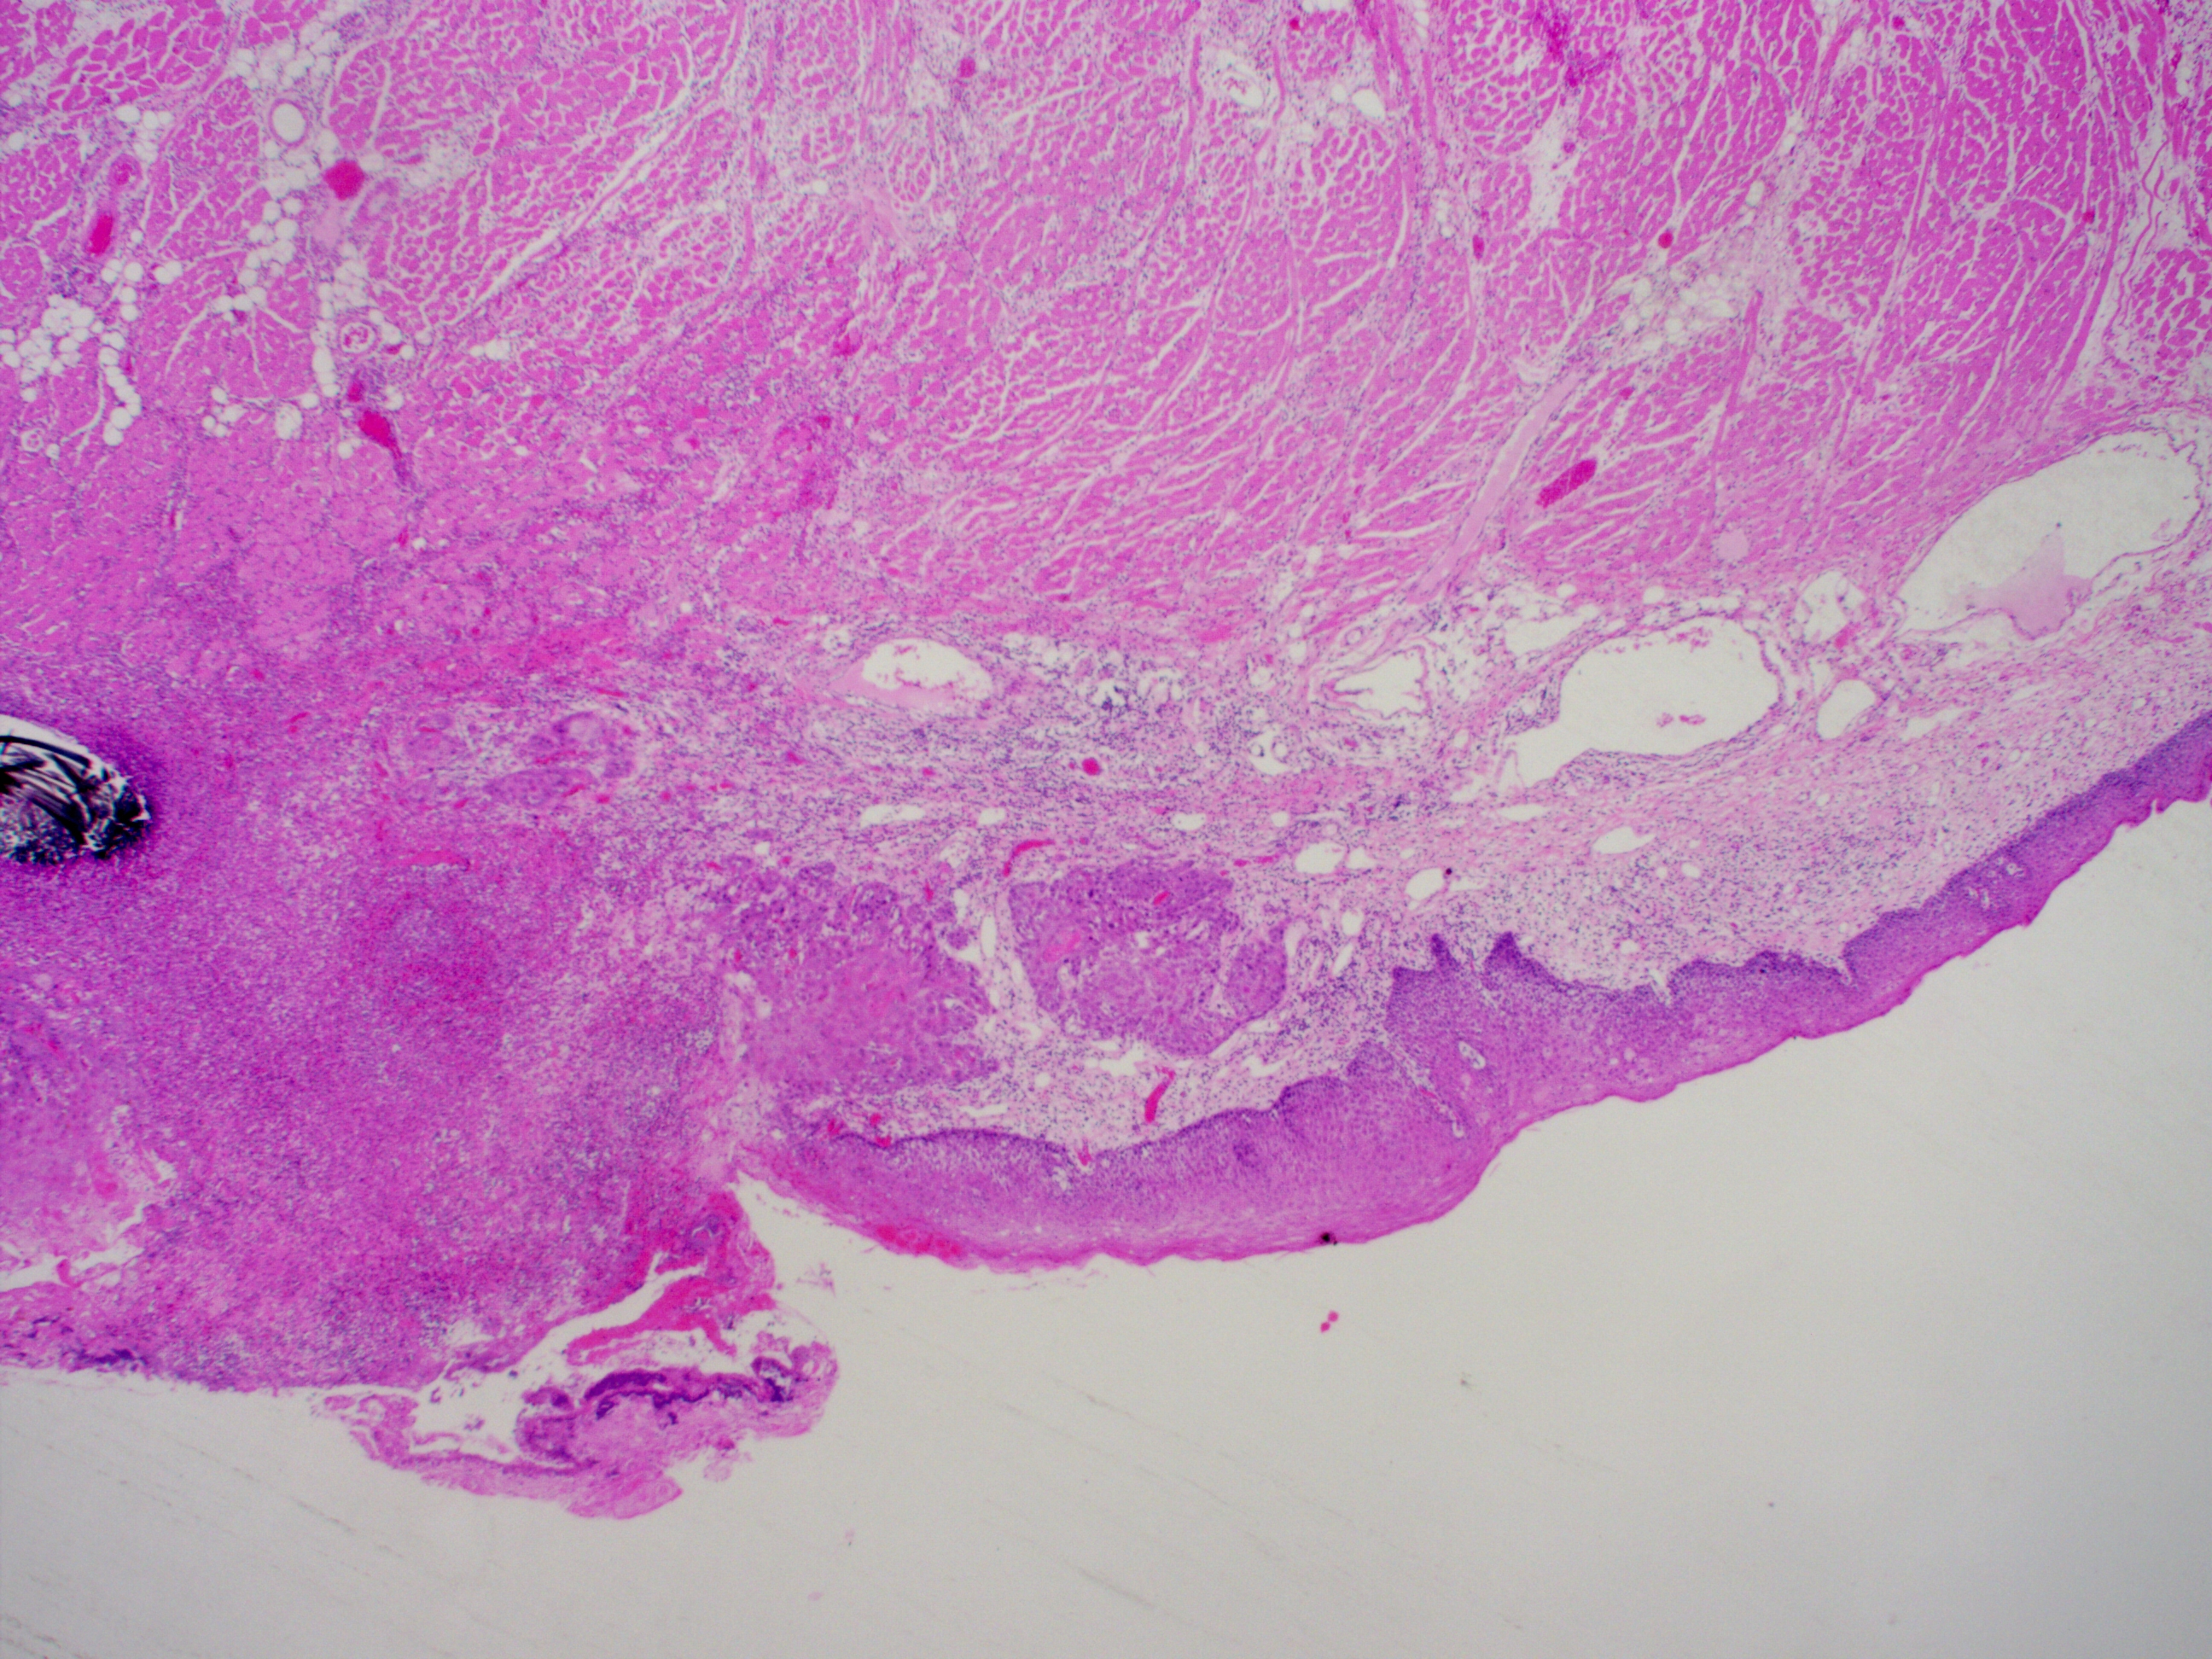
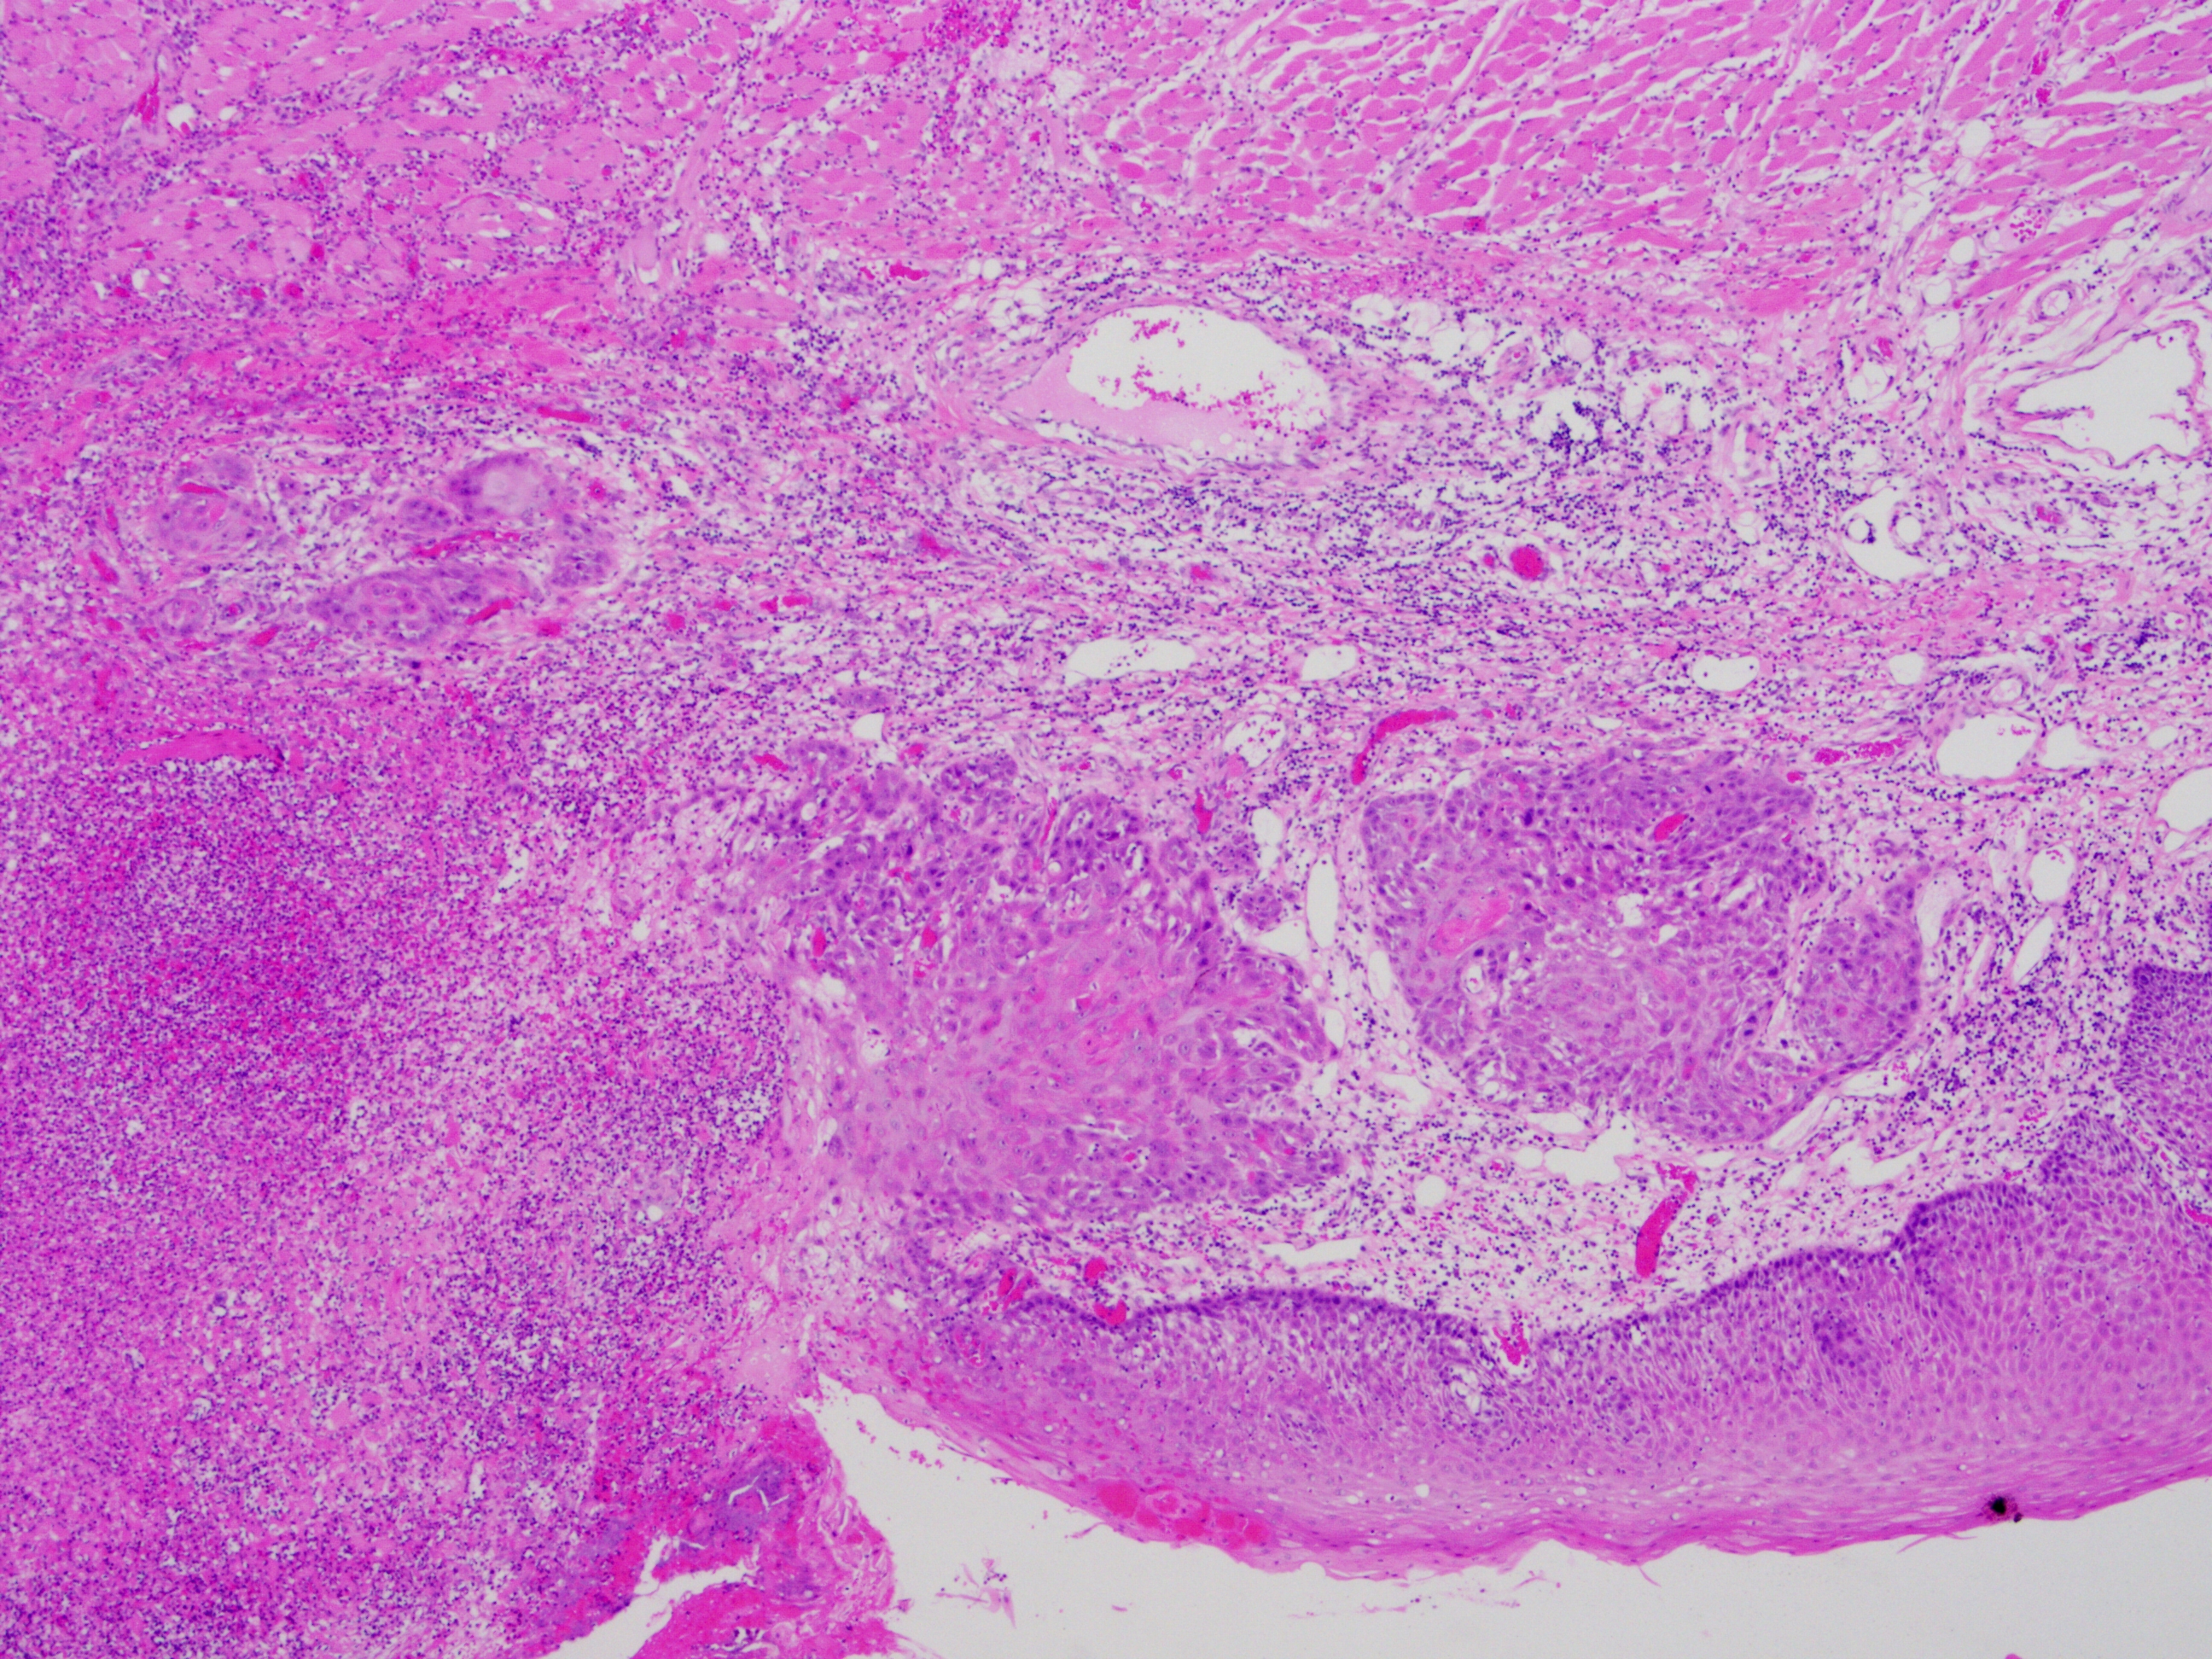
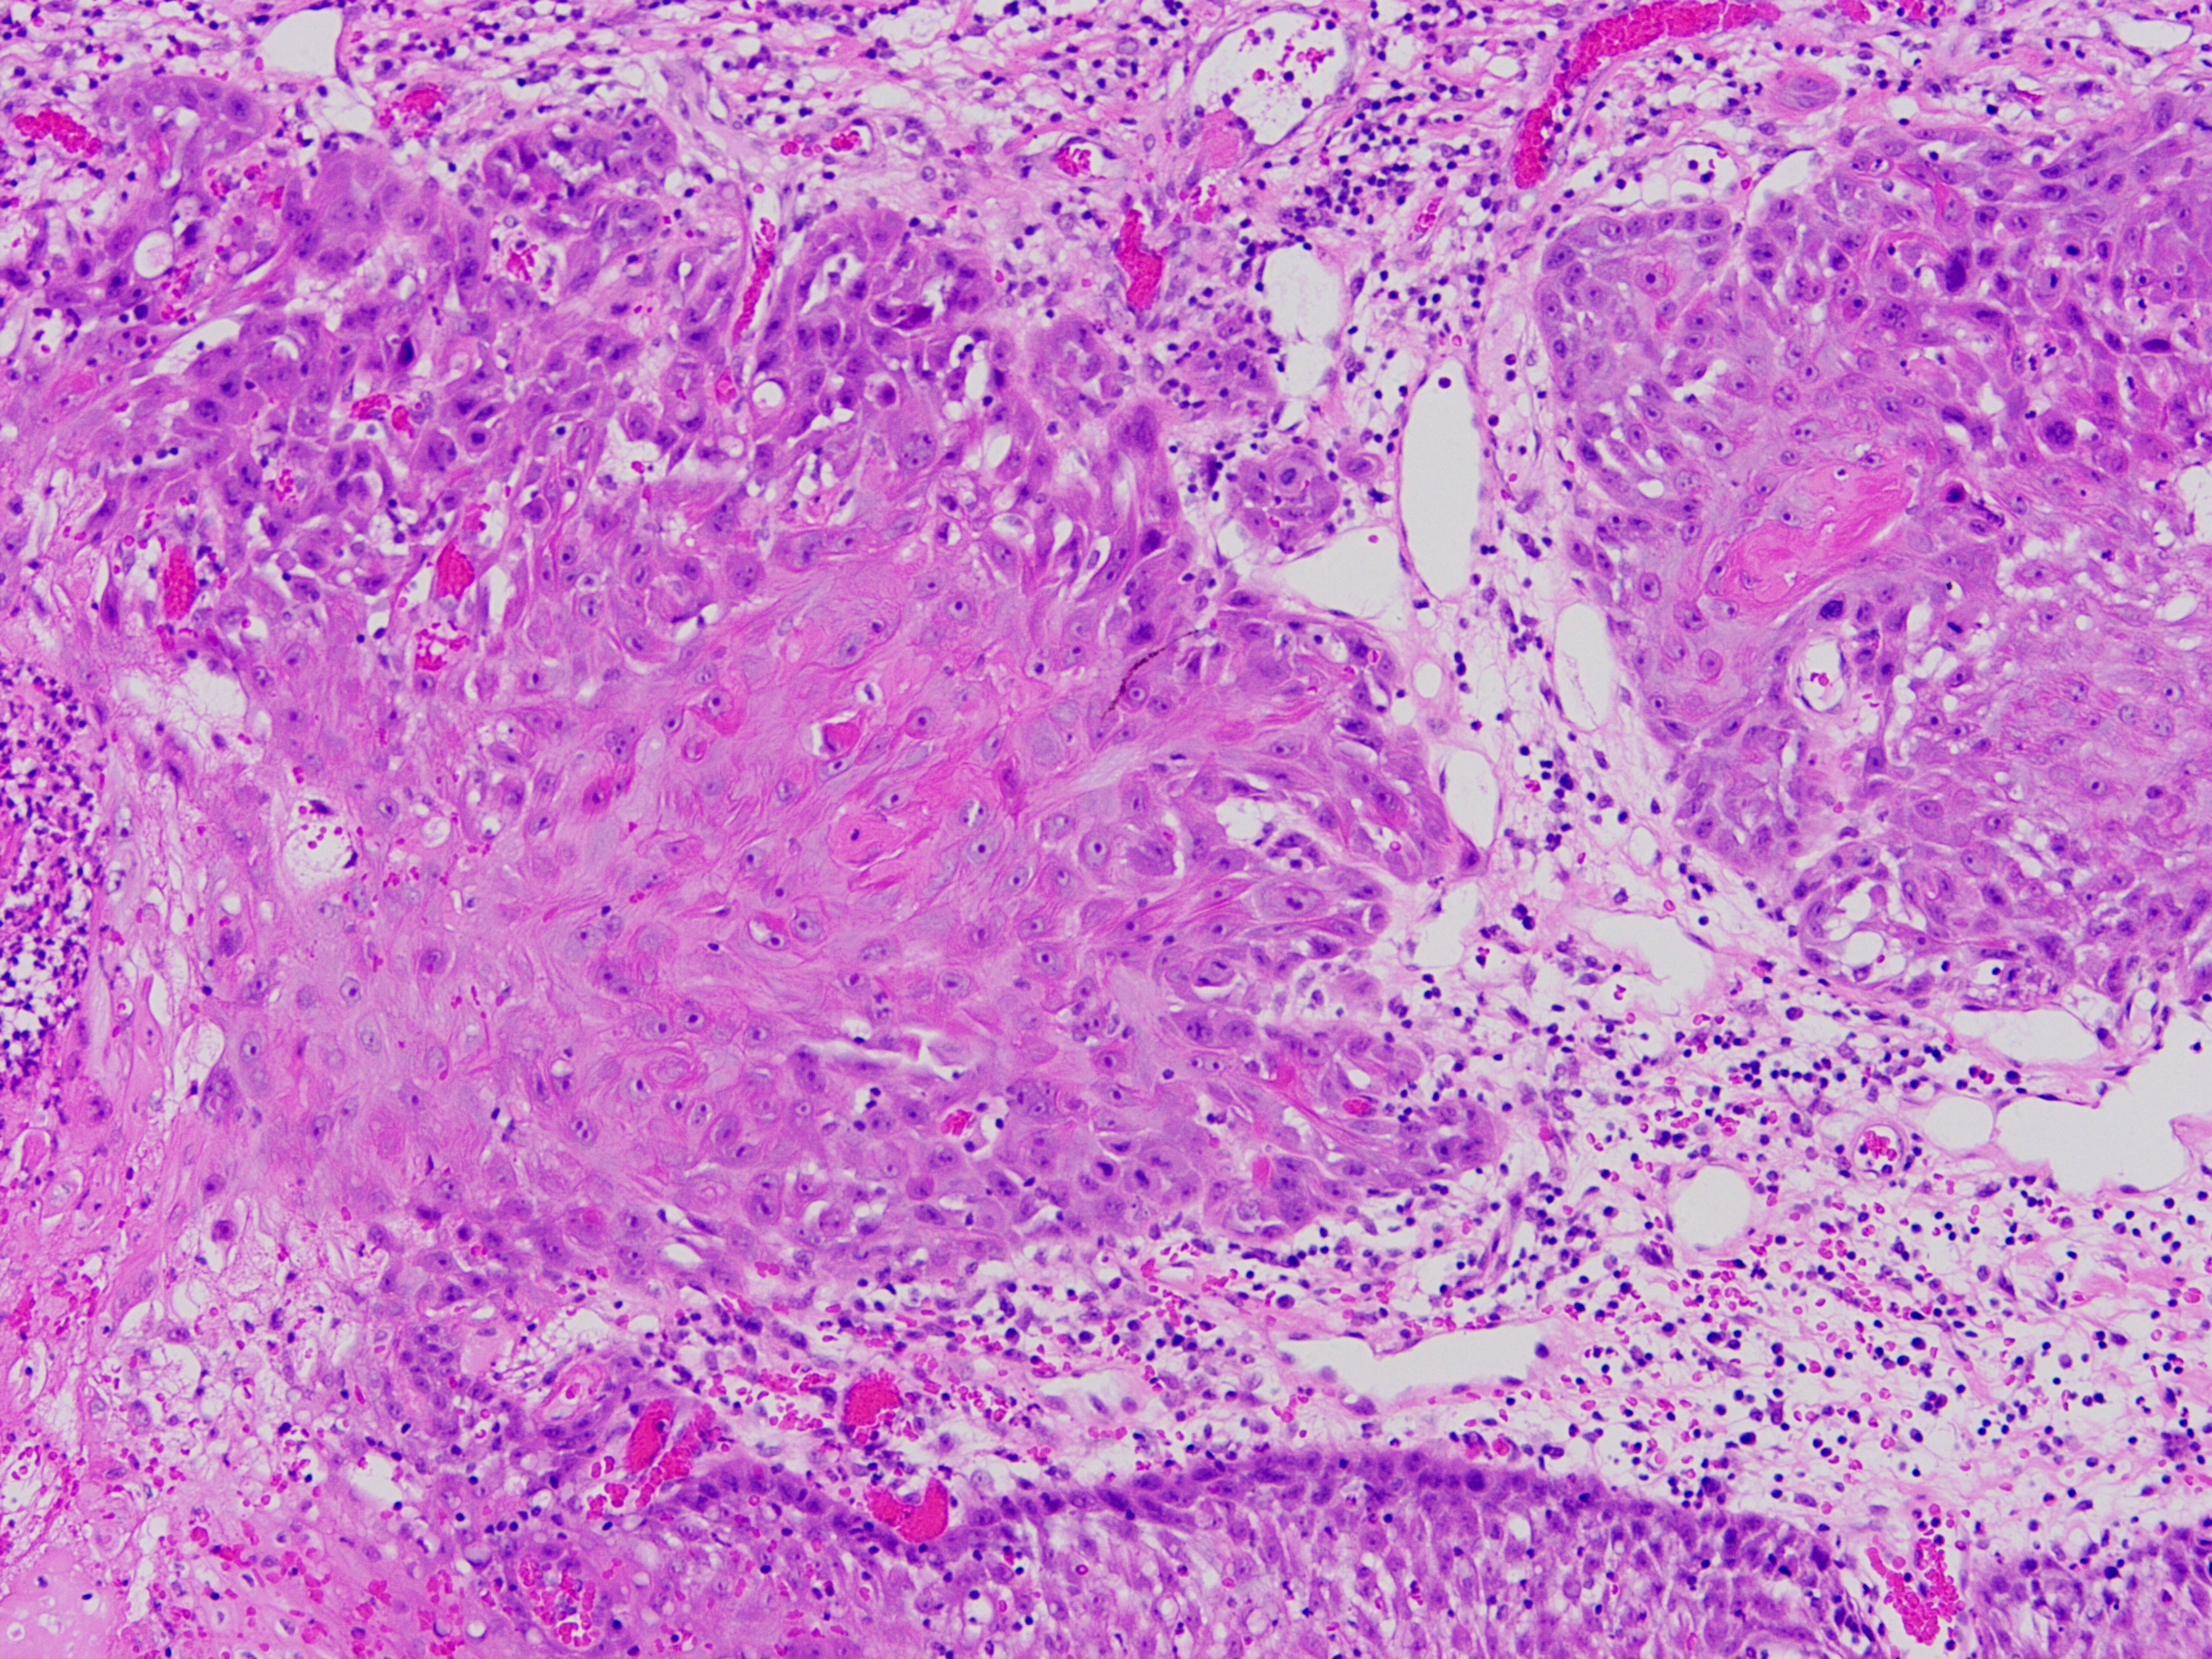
Paraffin section from the tongue, H&E: three microscope photos from the lesion with objectives of 2×, 4× and 10×, in that order.
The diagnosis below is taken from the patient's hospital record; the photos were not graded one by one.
Diagnosis: squamous cell carcinoma
Histologic grade: well differentiated